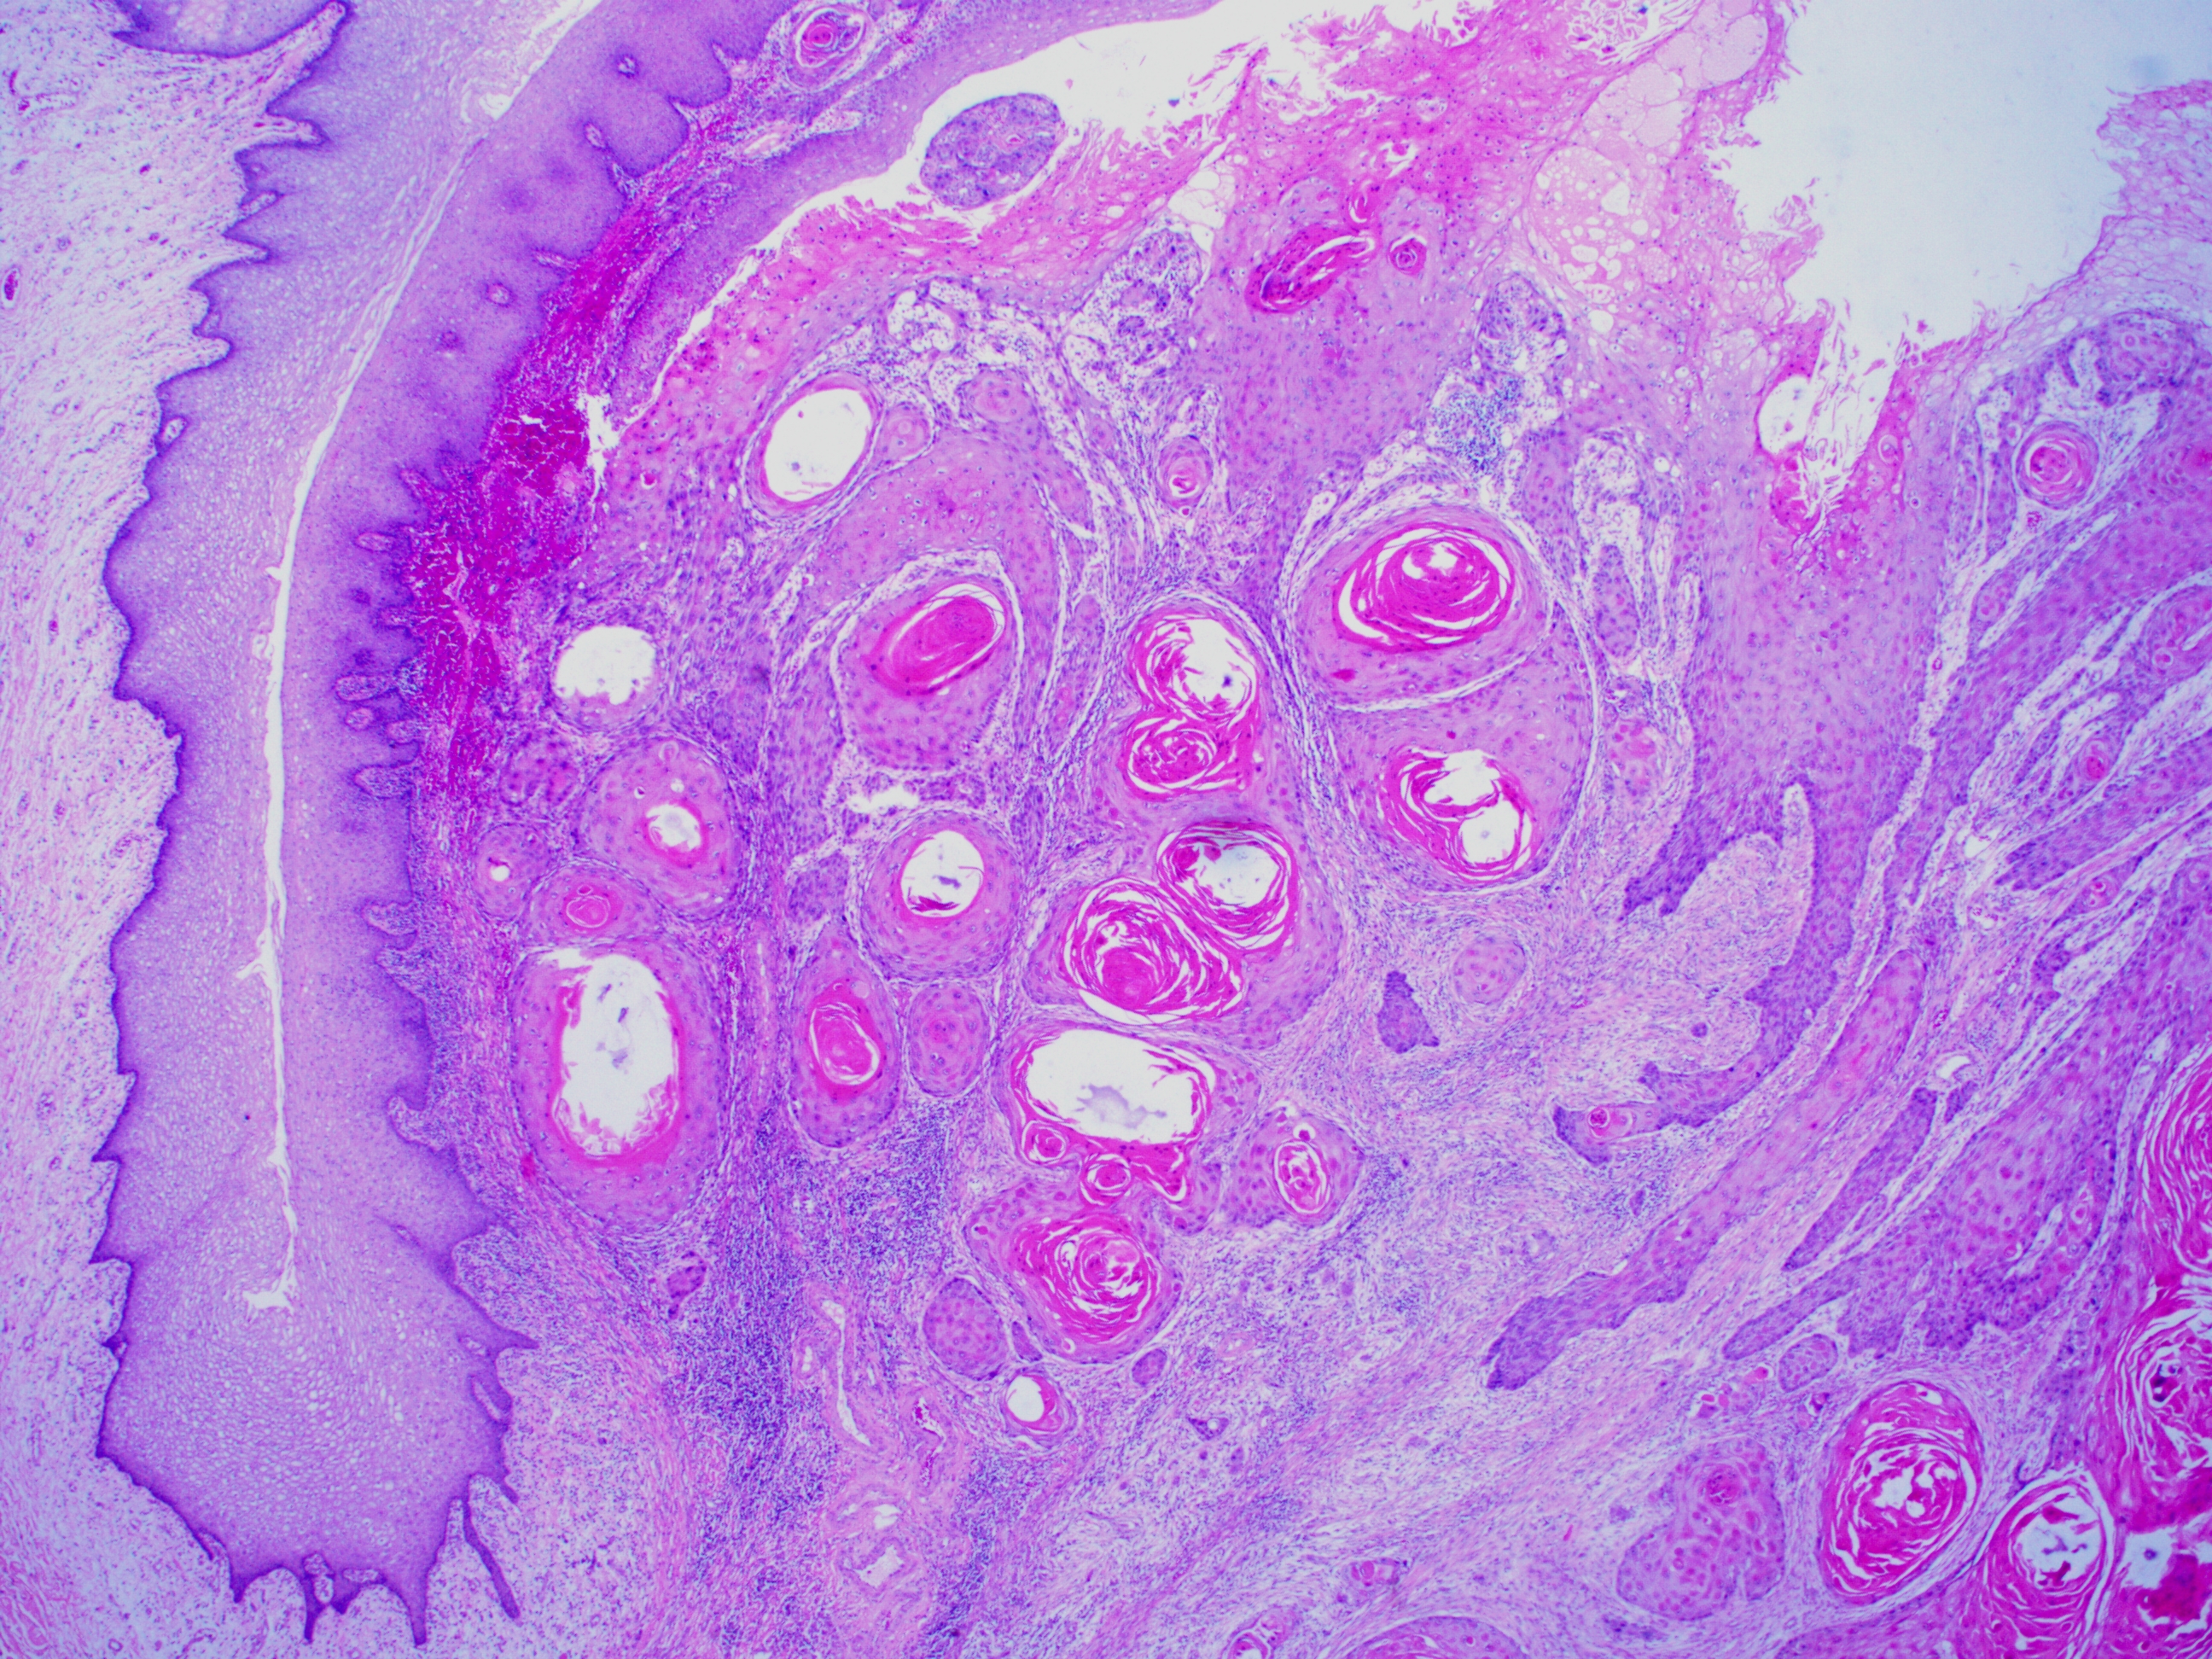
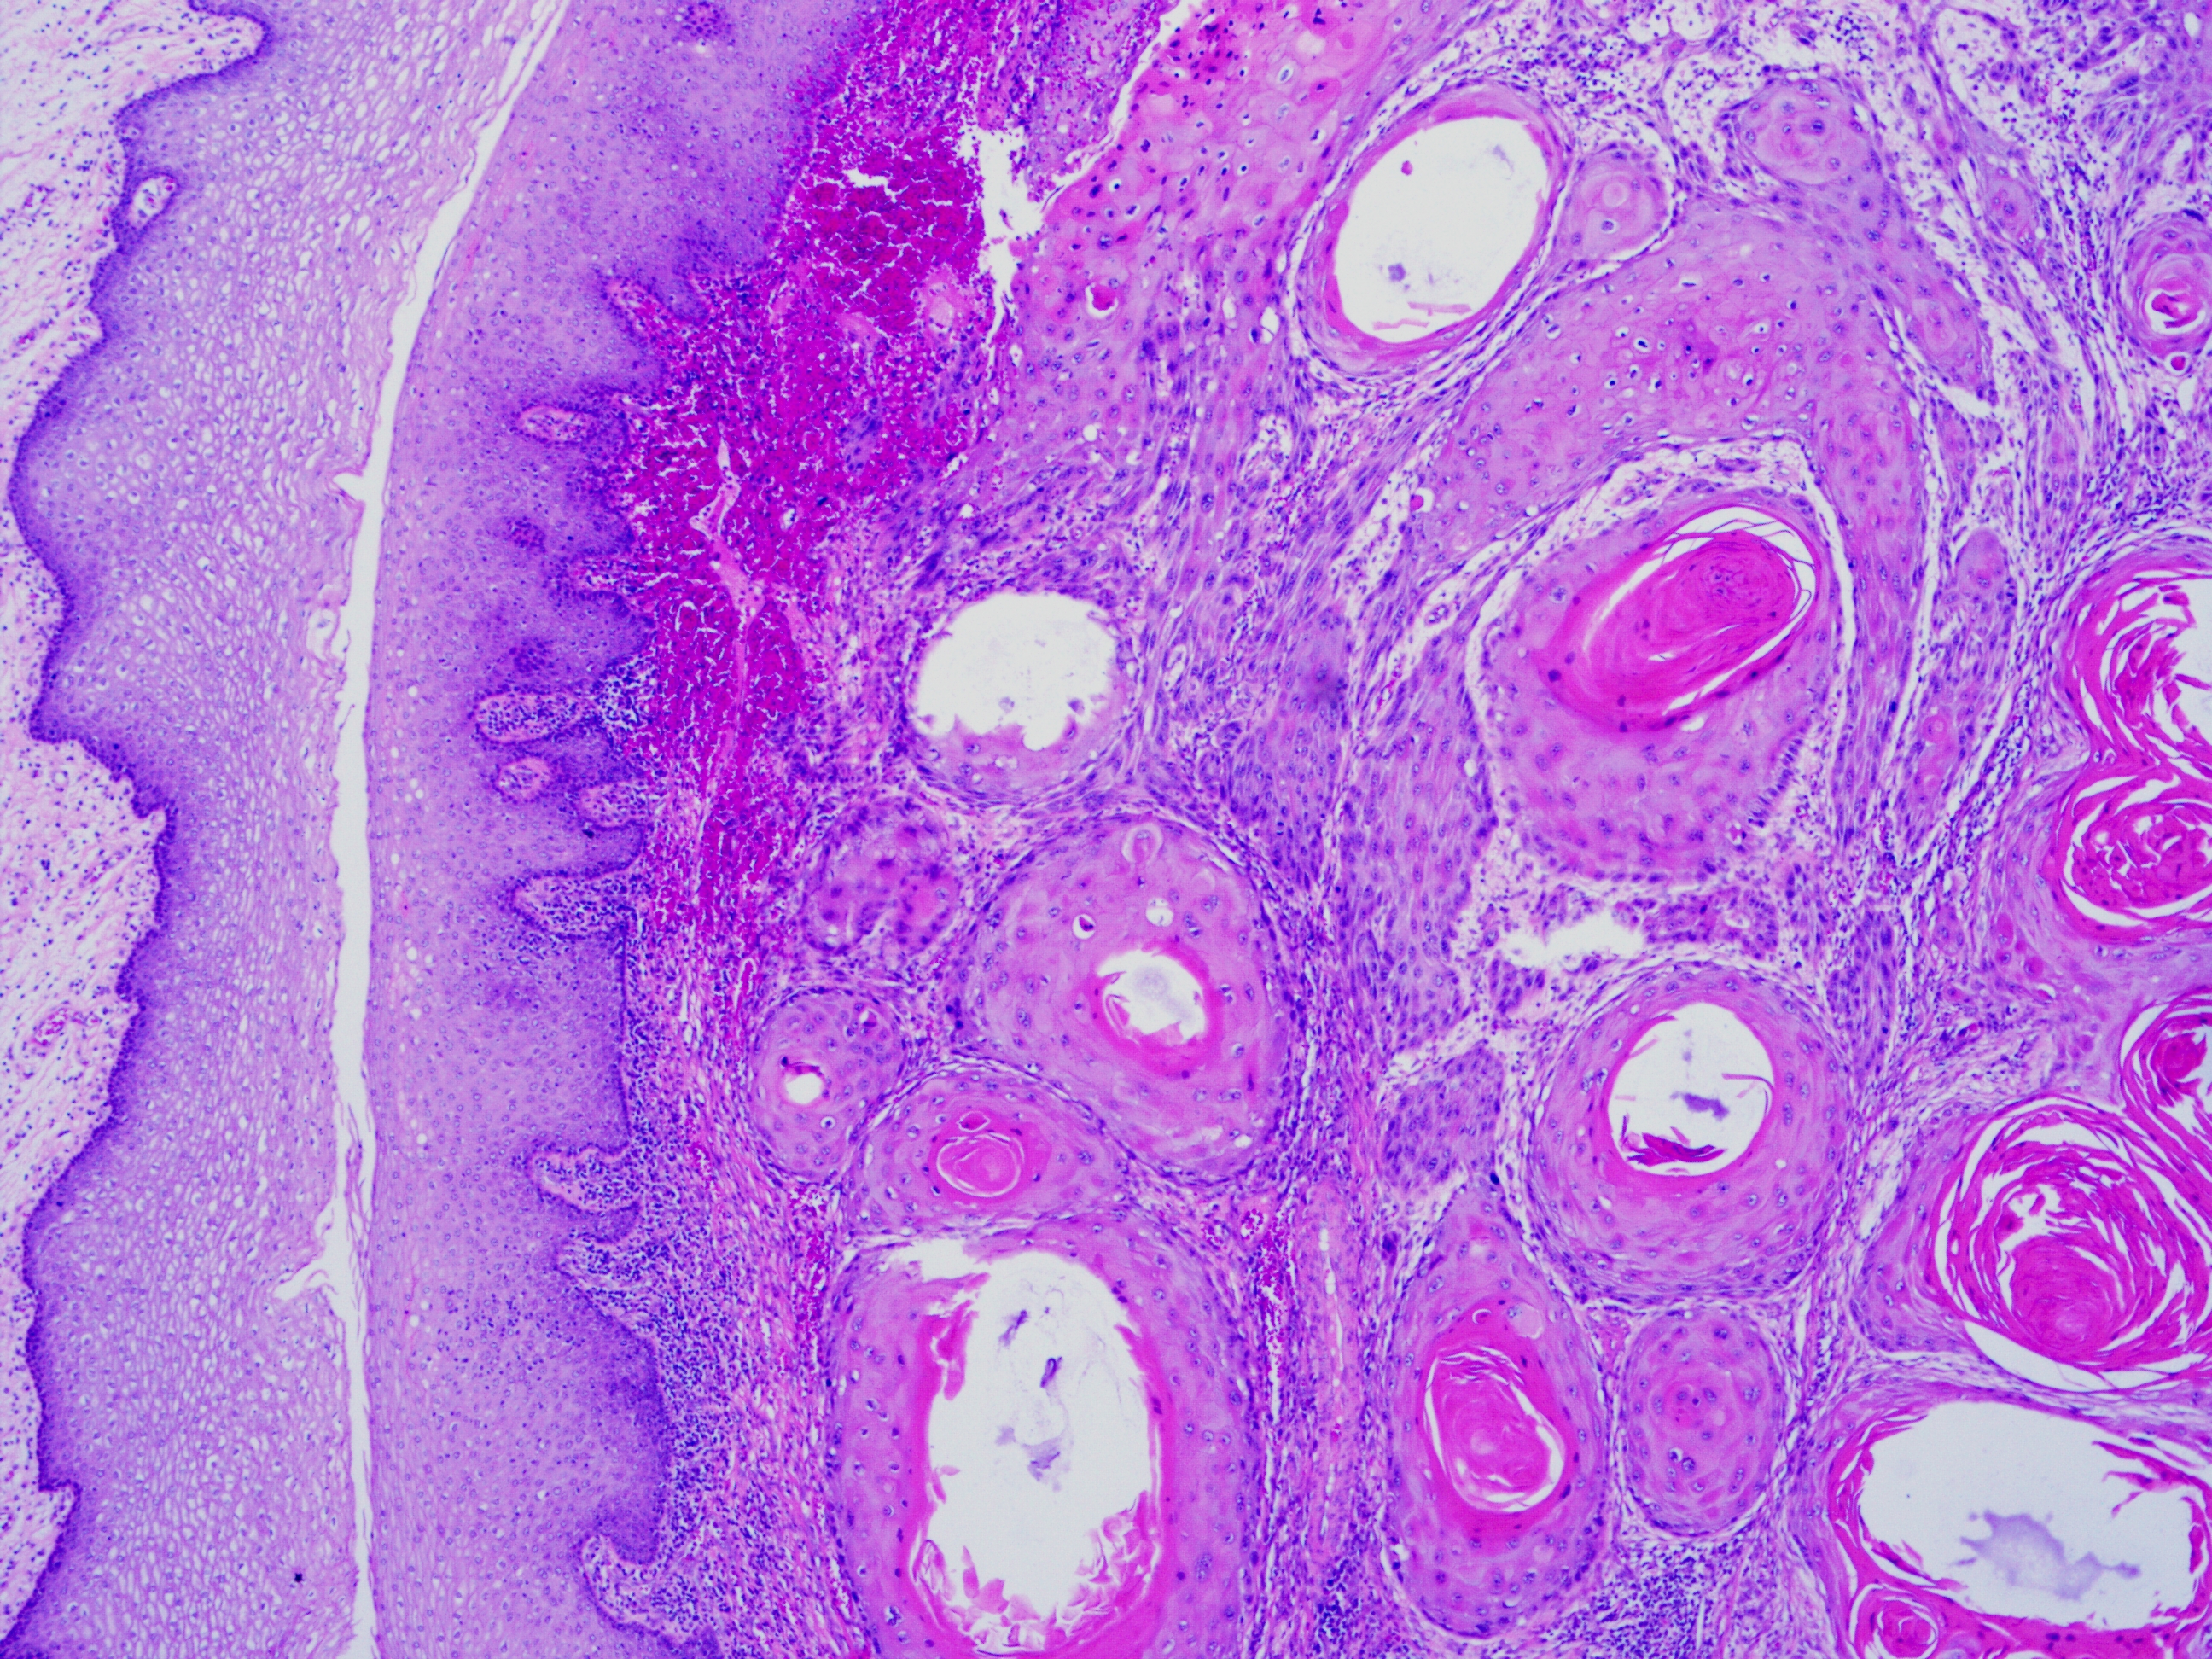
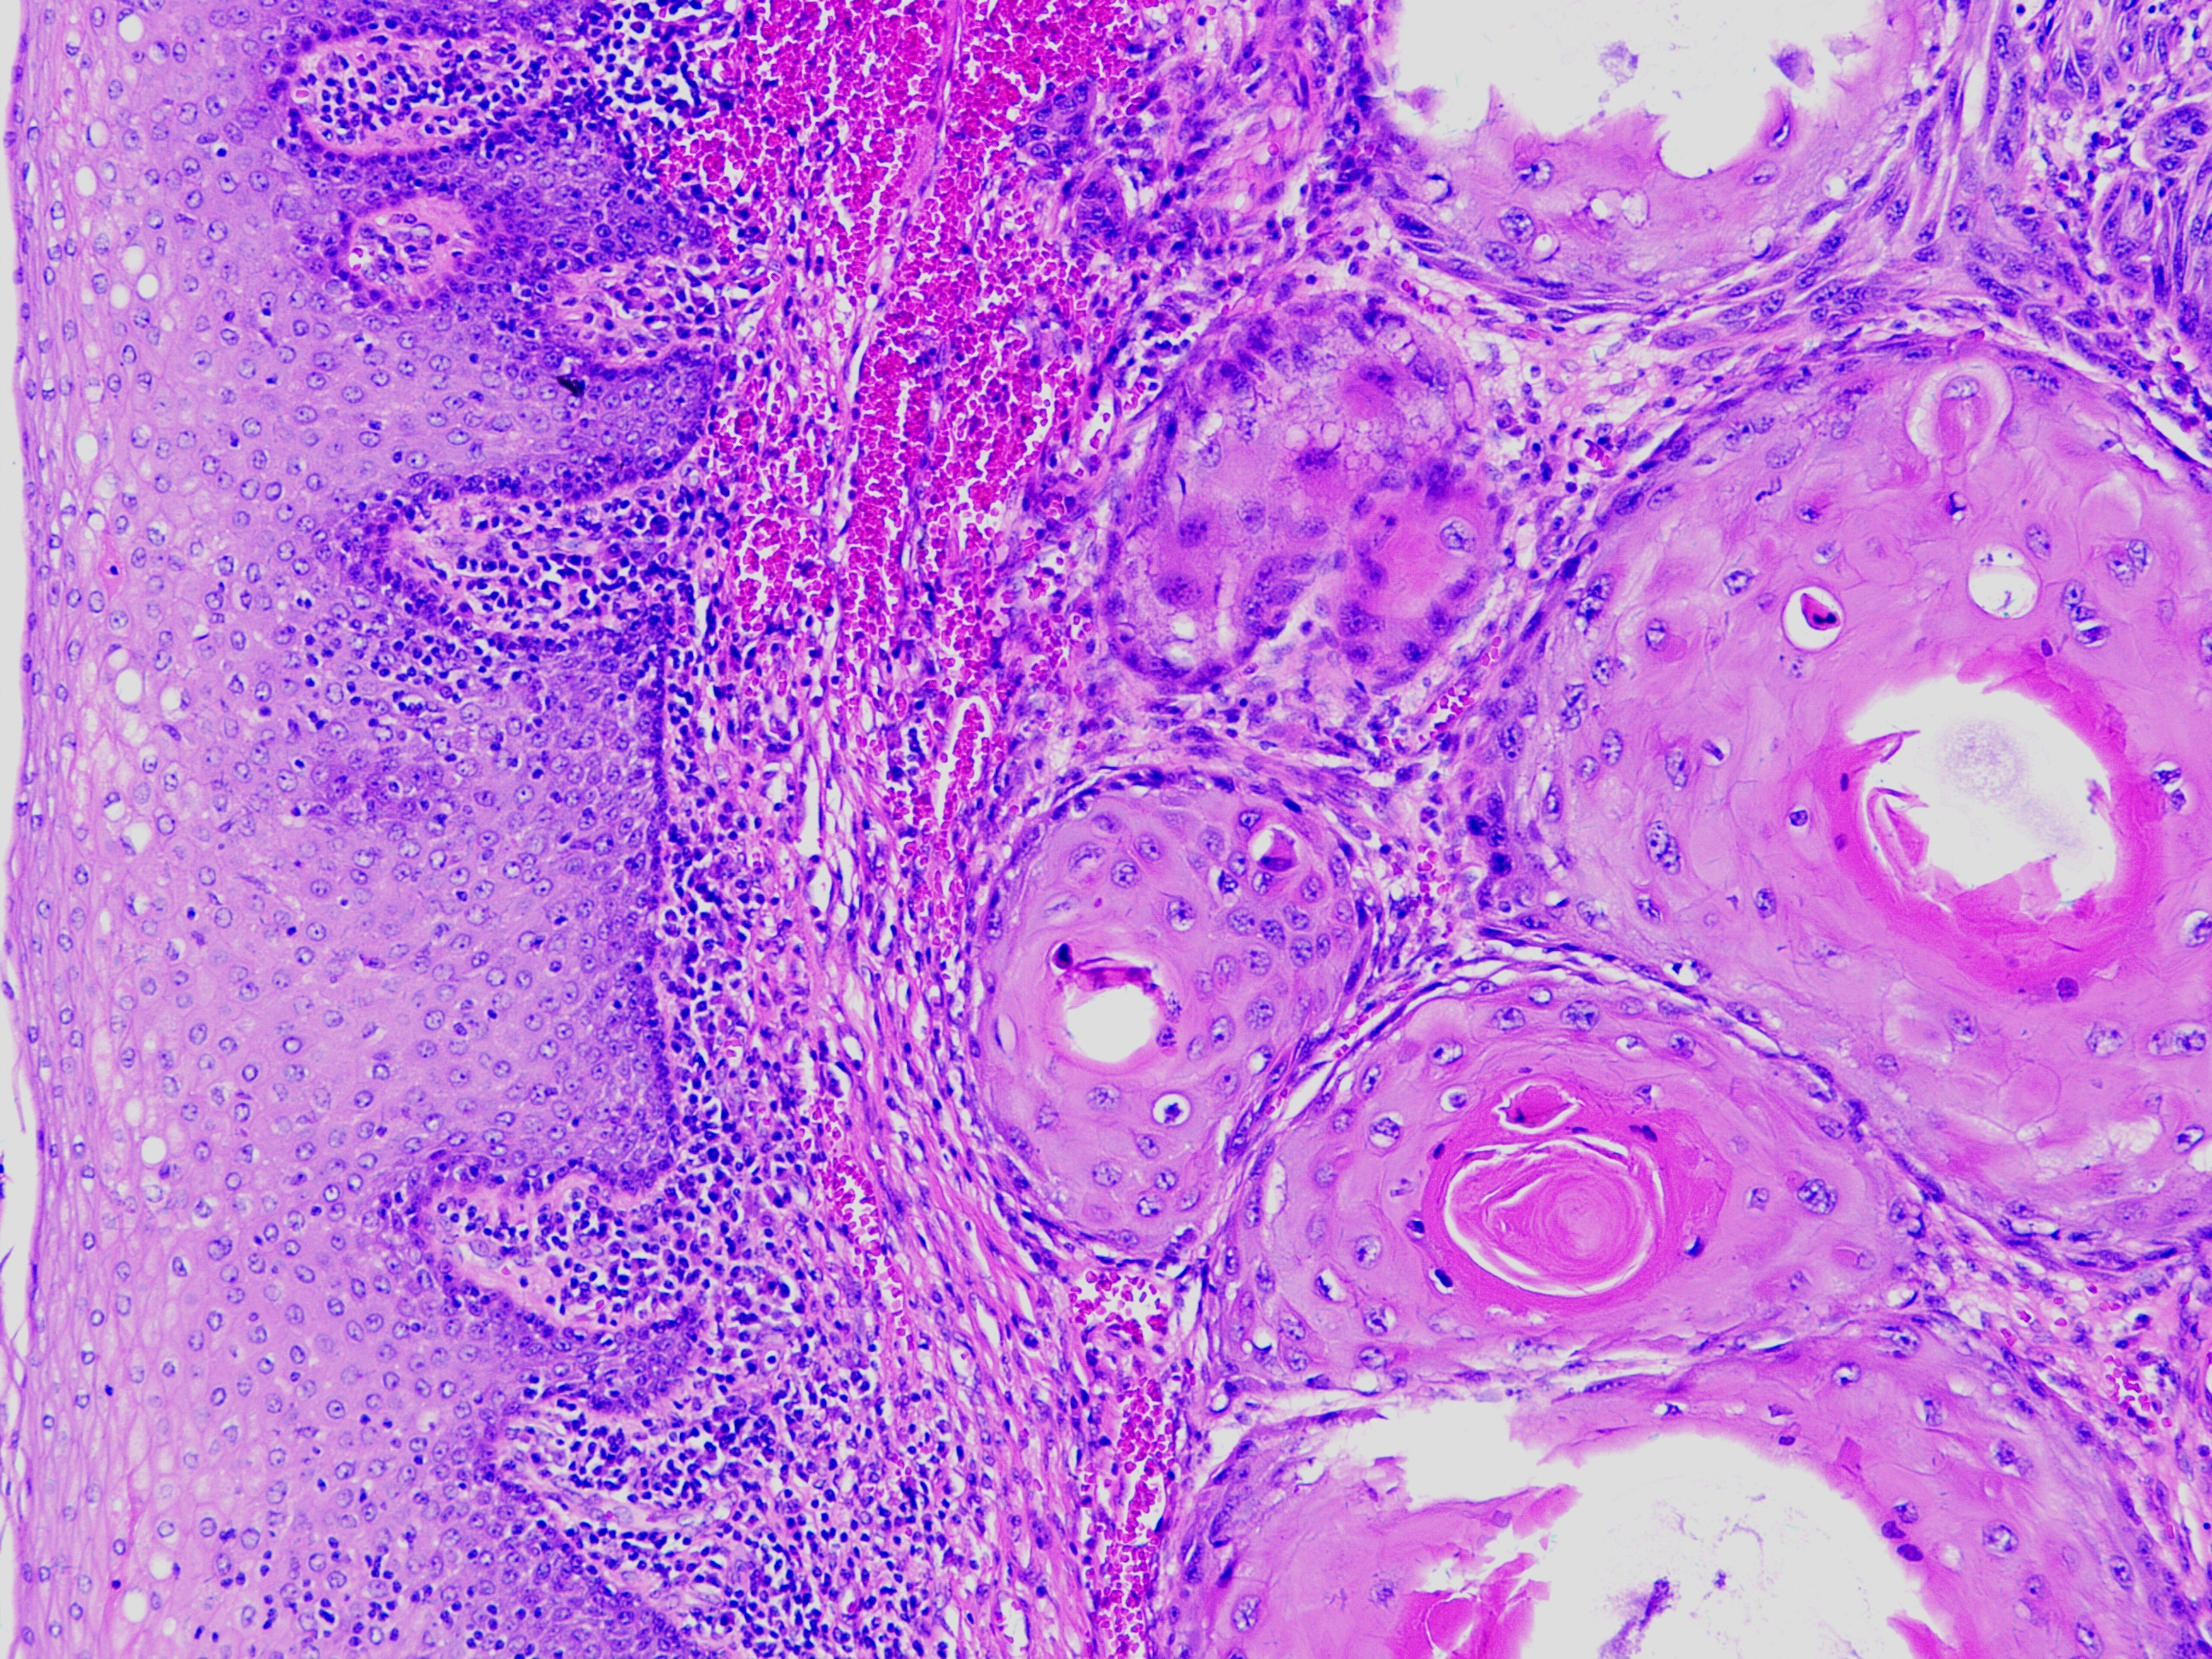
Formalin-fixed, paraffin-embedded tissue from the gingiva or jaw, stained with H&E; three microscope photos from the lesion at original magnifications of x20, x40 and x100, in that order.
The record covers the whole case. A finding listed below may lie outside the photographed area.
The patient's tumor was reported as oral squamous cell carcinoma, well differentiated. The patient's record lists lymph node metastasis. No evidence of vascular invasion or perineural invasion is recorded. The resection margin was recorded as negative.